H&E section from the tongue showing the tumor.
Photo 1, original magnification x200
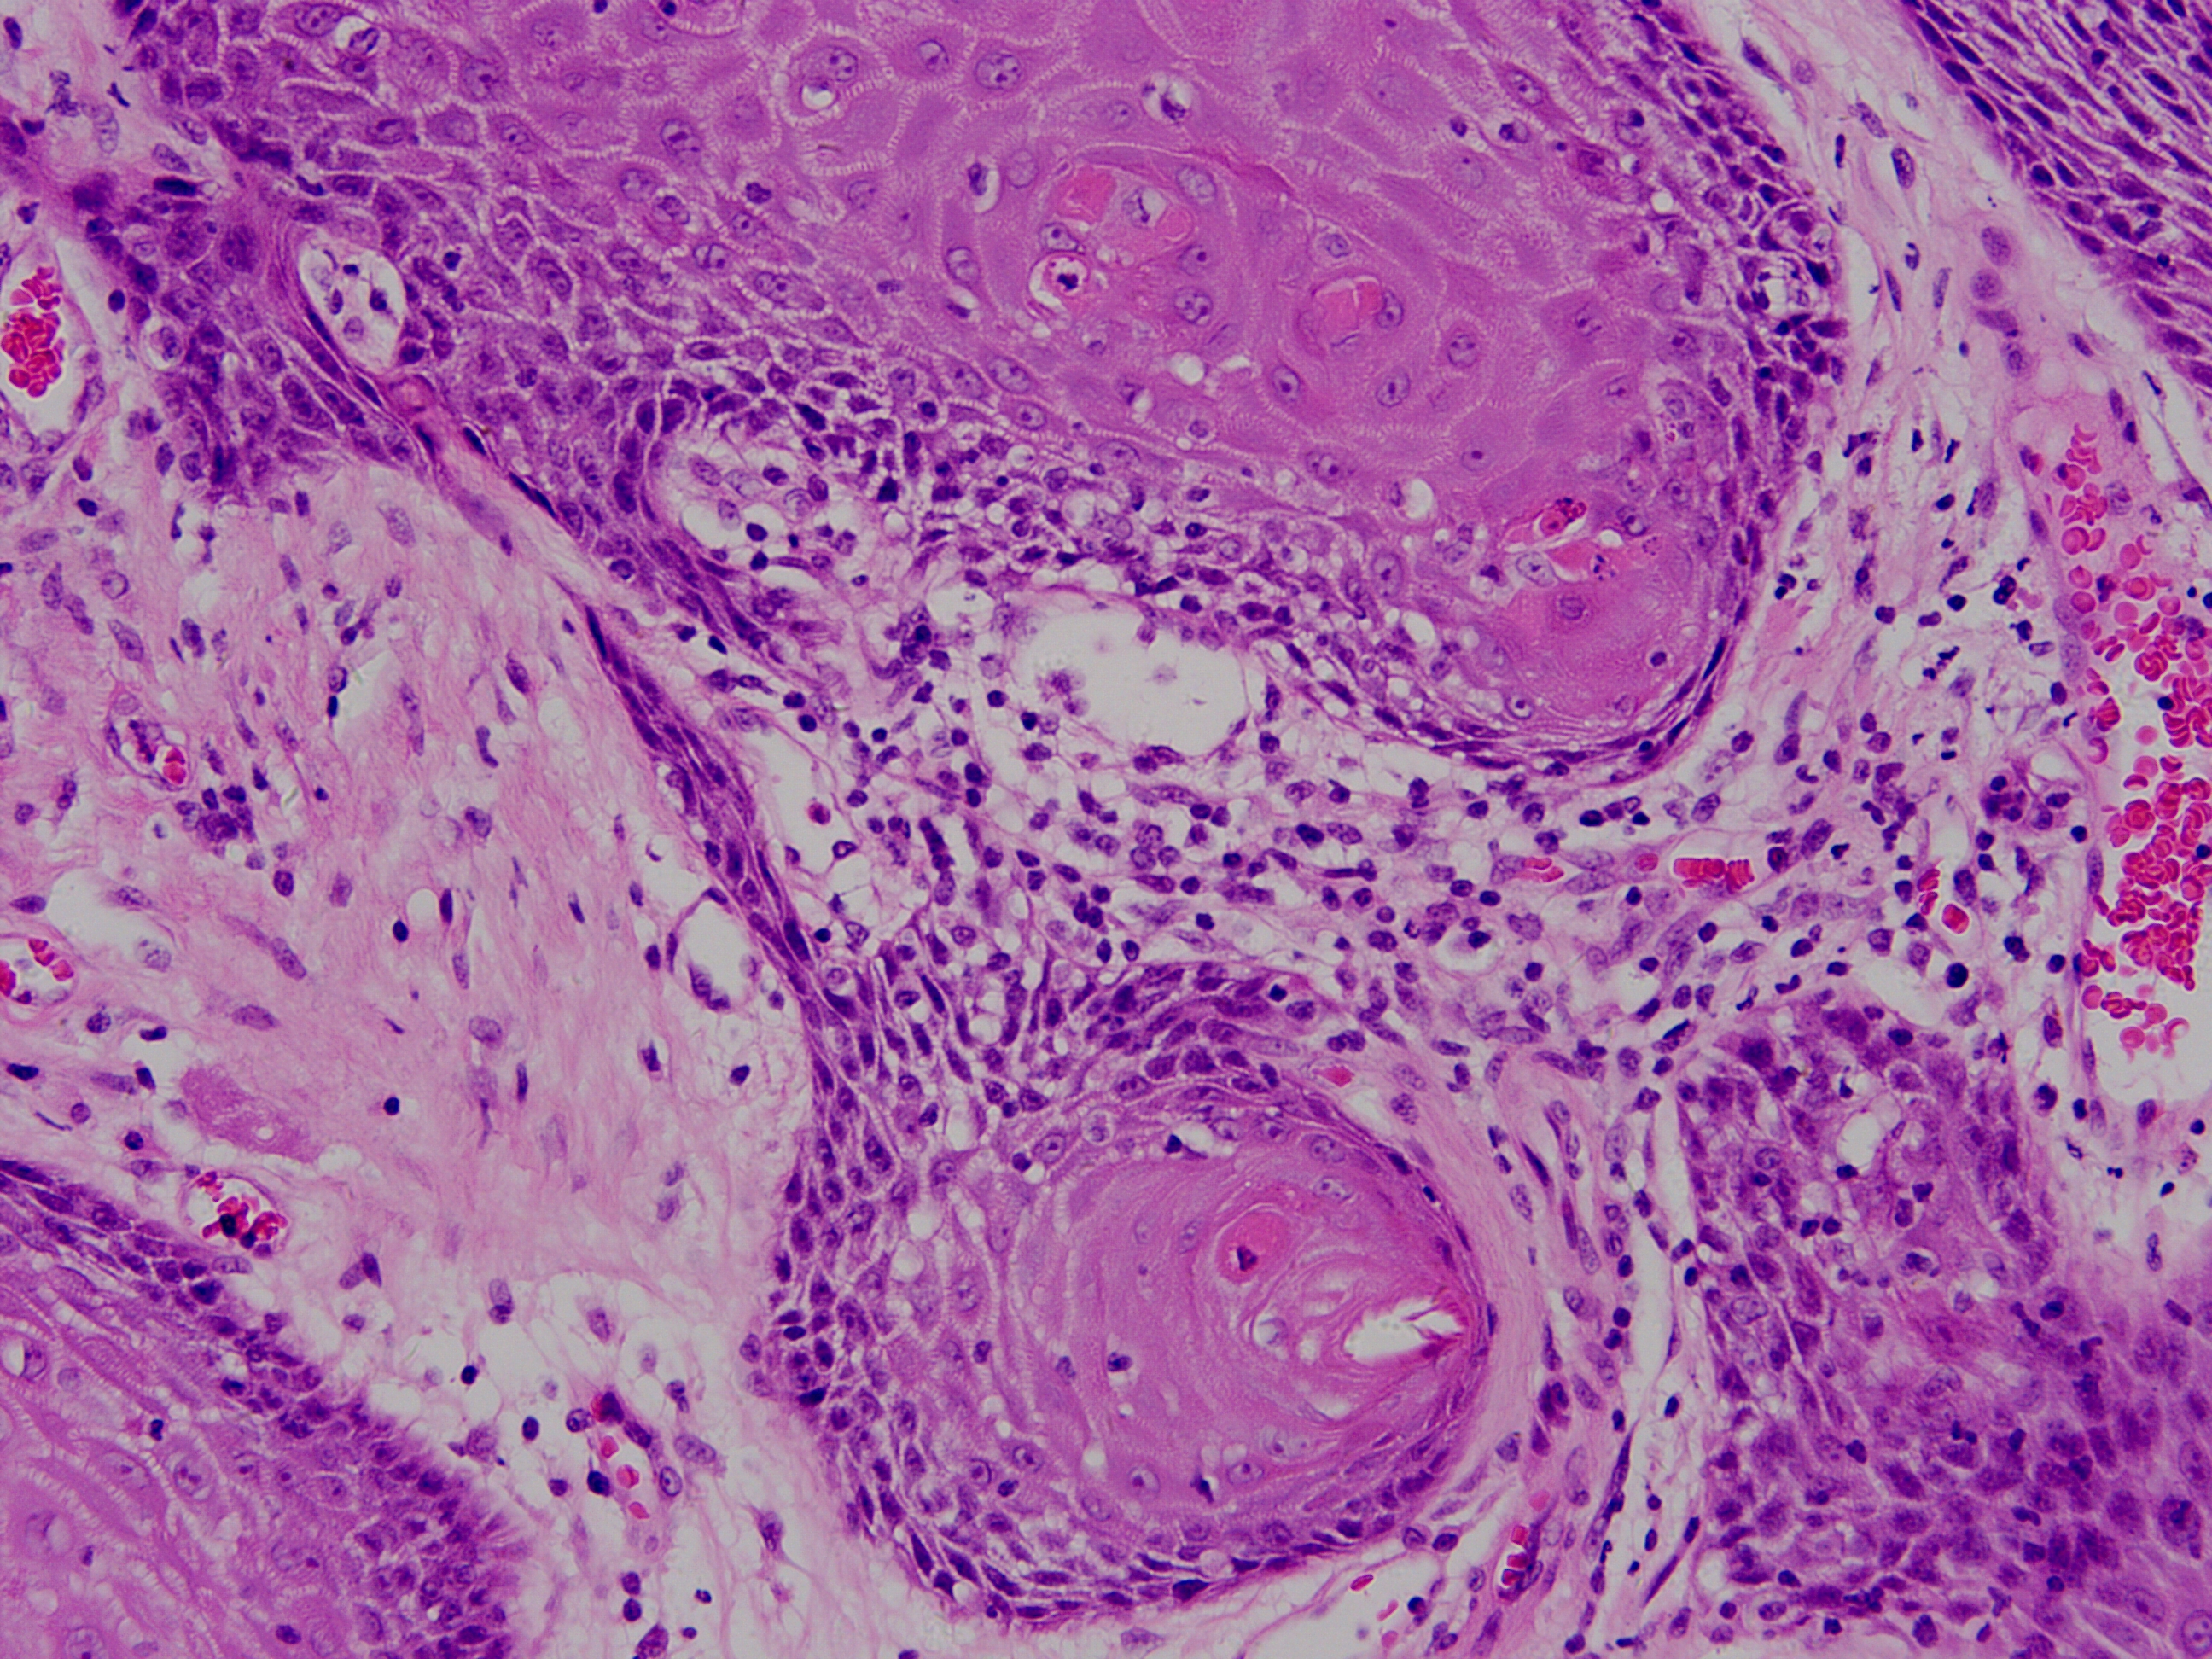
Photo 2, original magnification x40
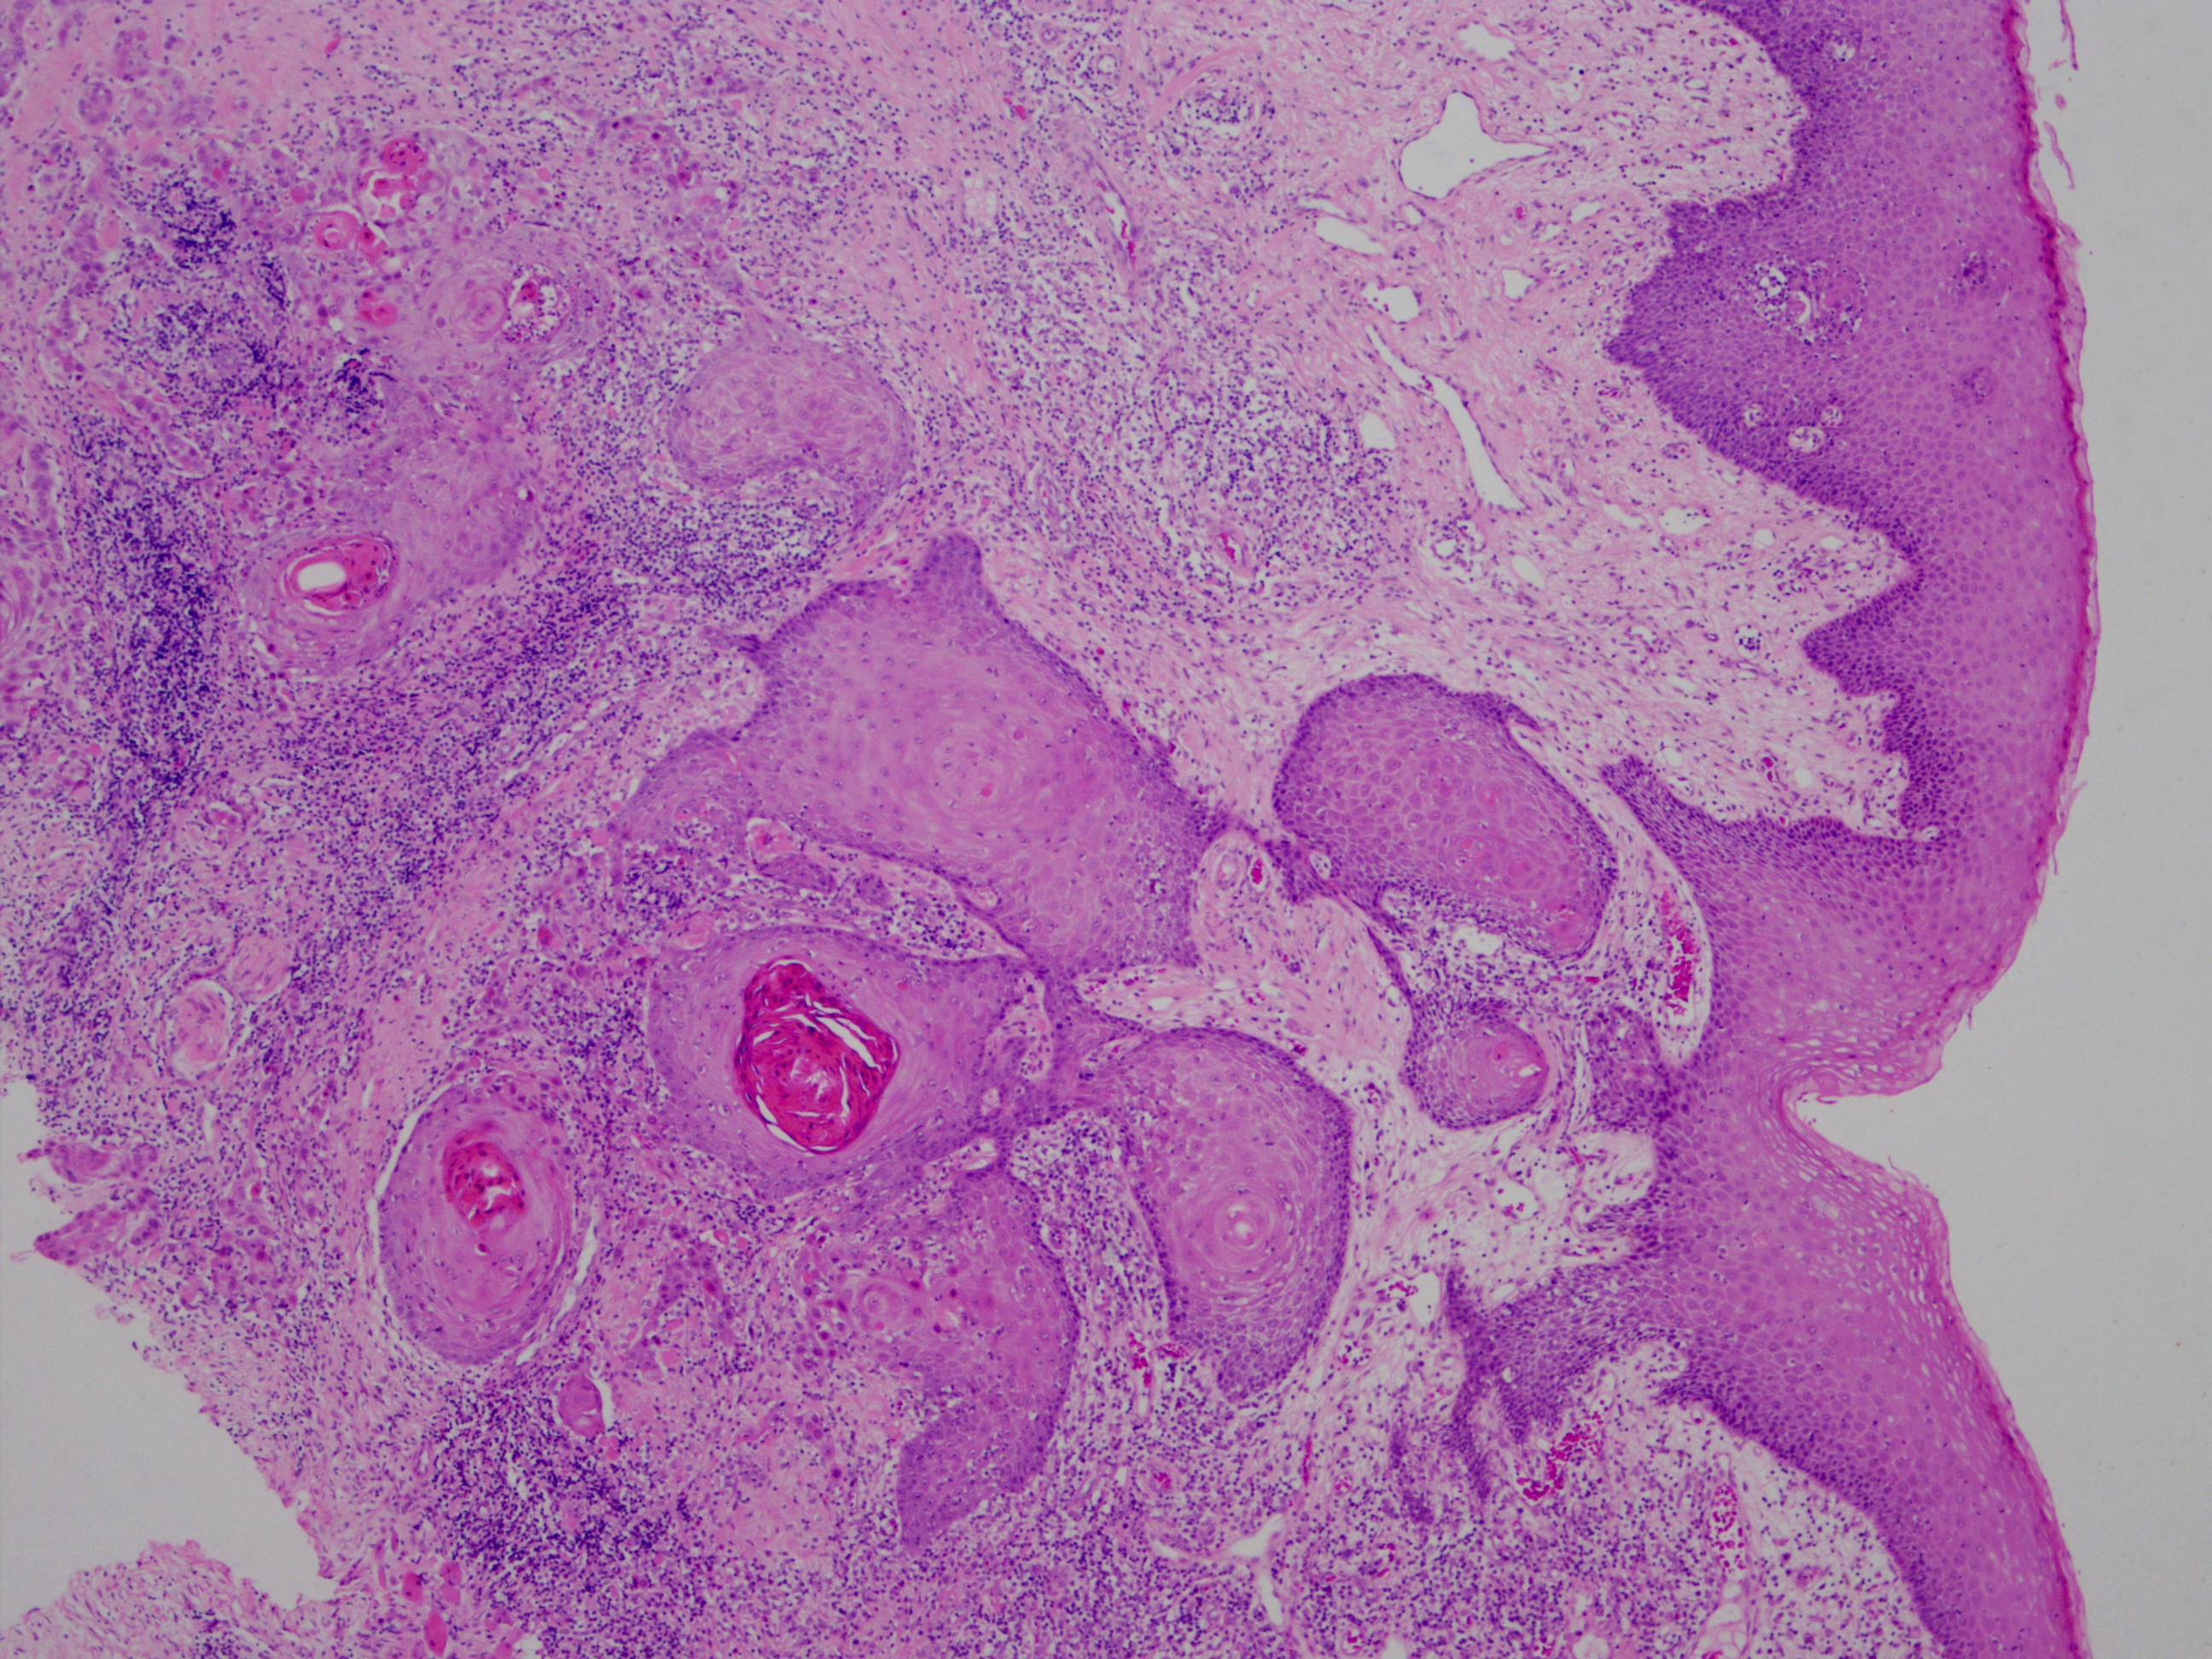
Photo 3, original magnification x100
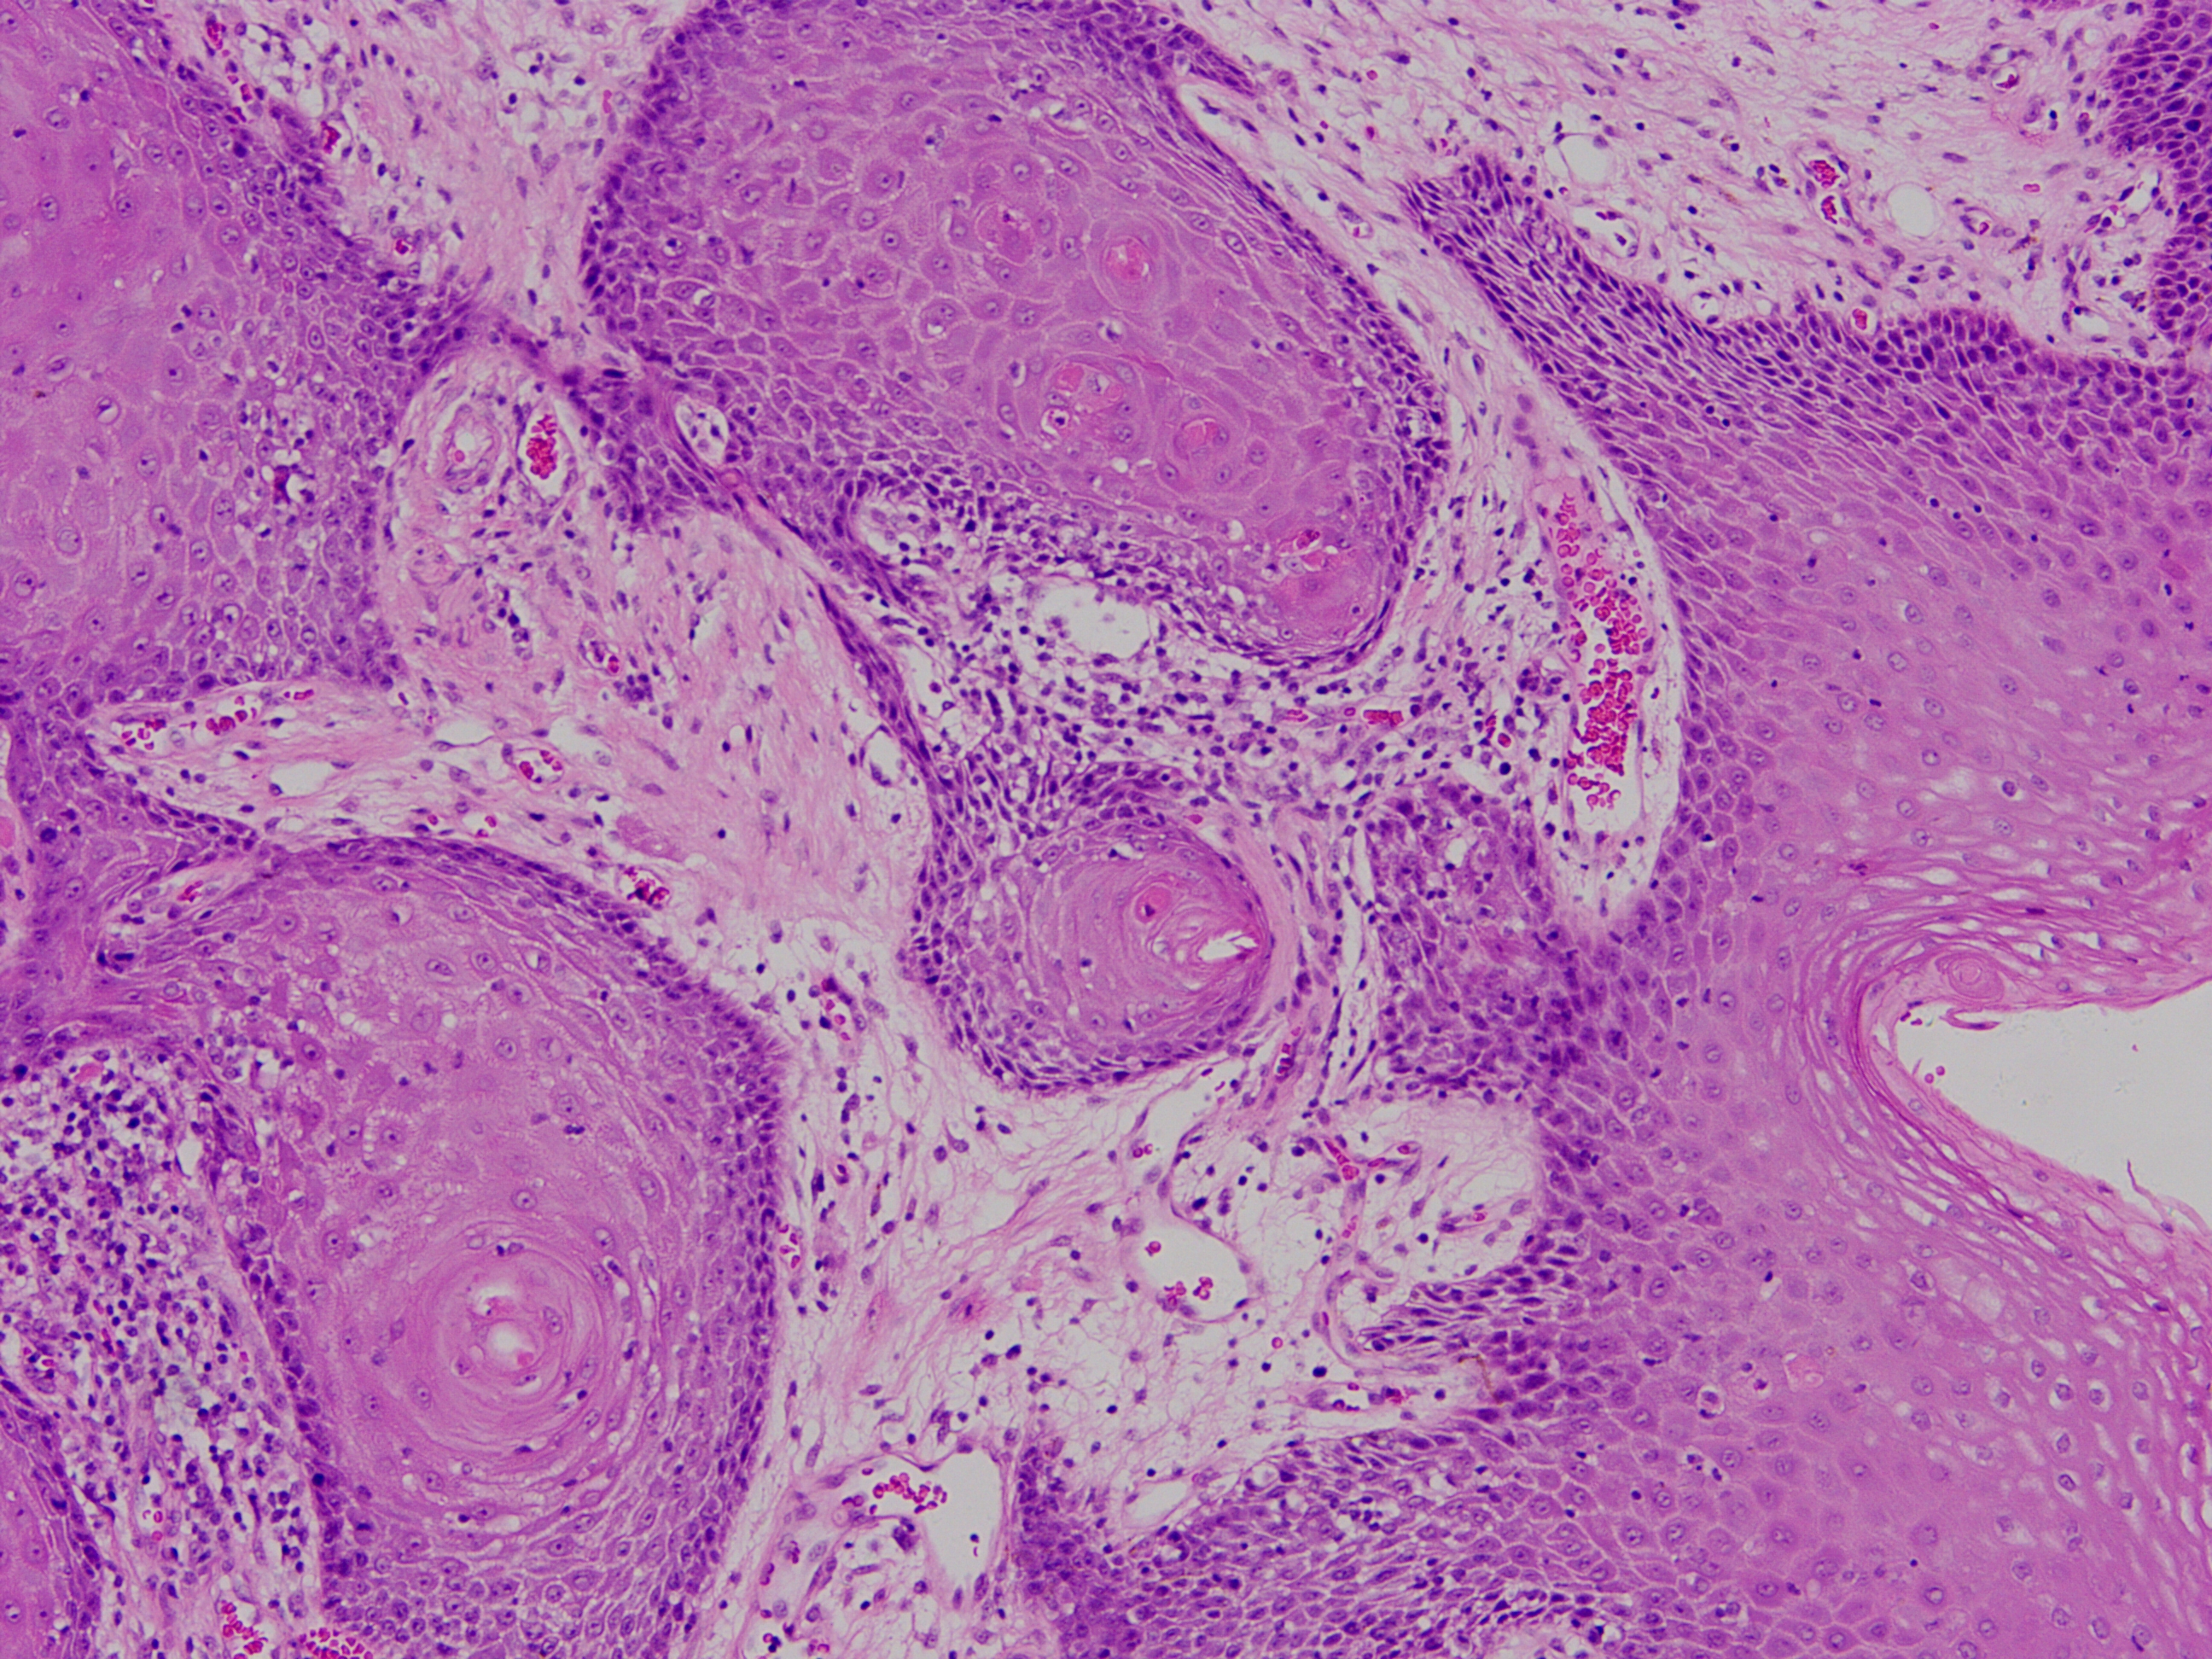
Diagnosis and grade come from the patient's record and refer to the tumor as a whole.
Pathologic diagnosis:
Moderately differentiated oral squamous cell carcinoma.